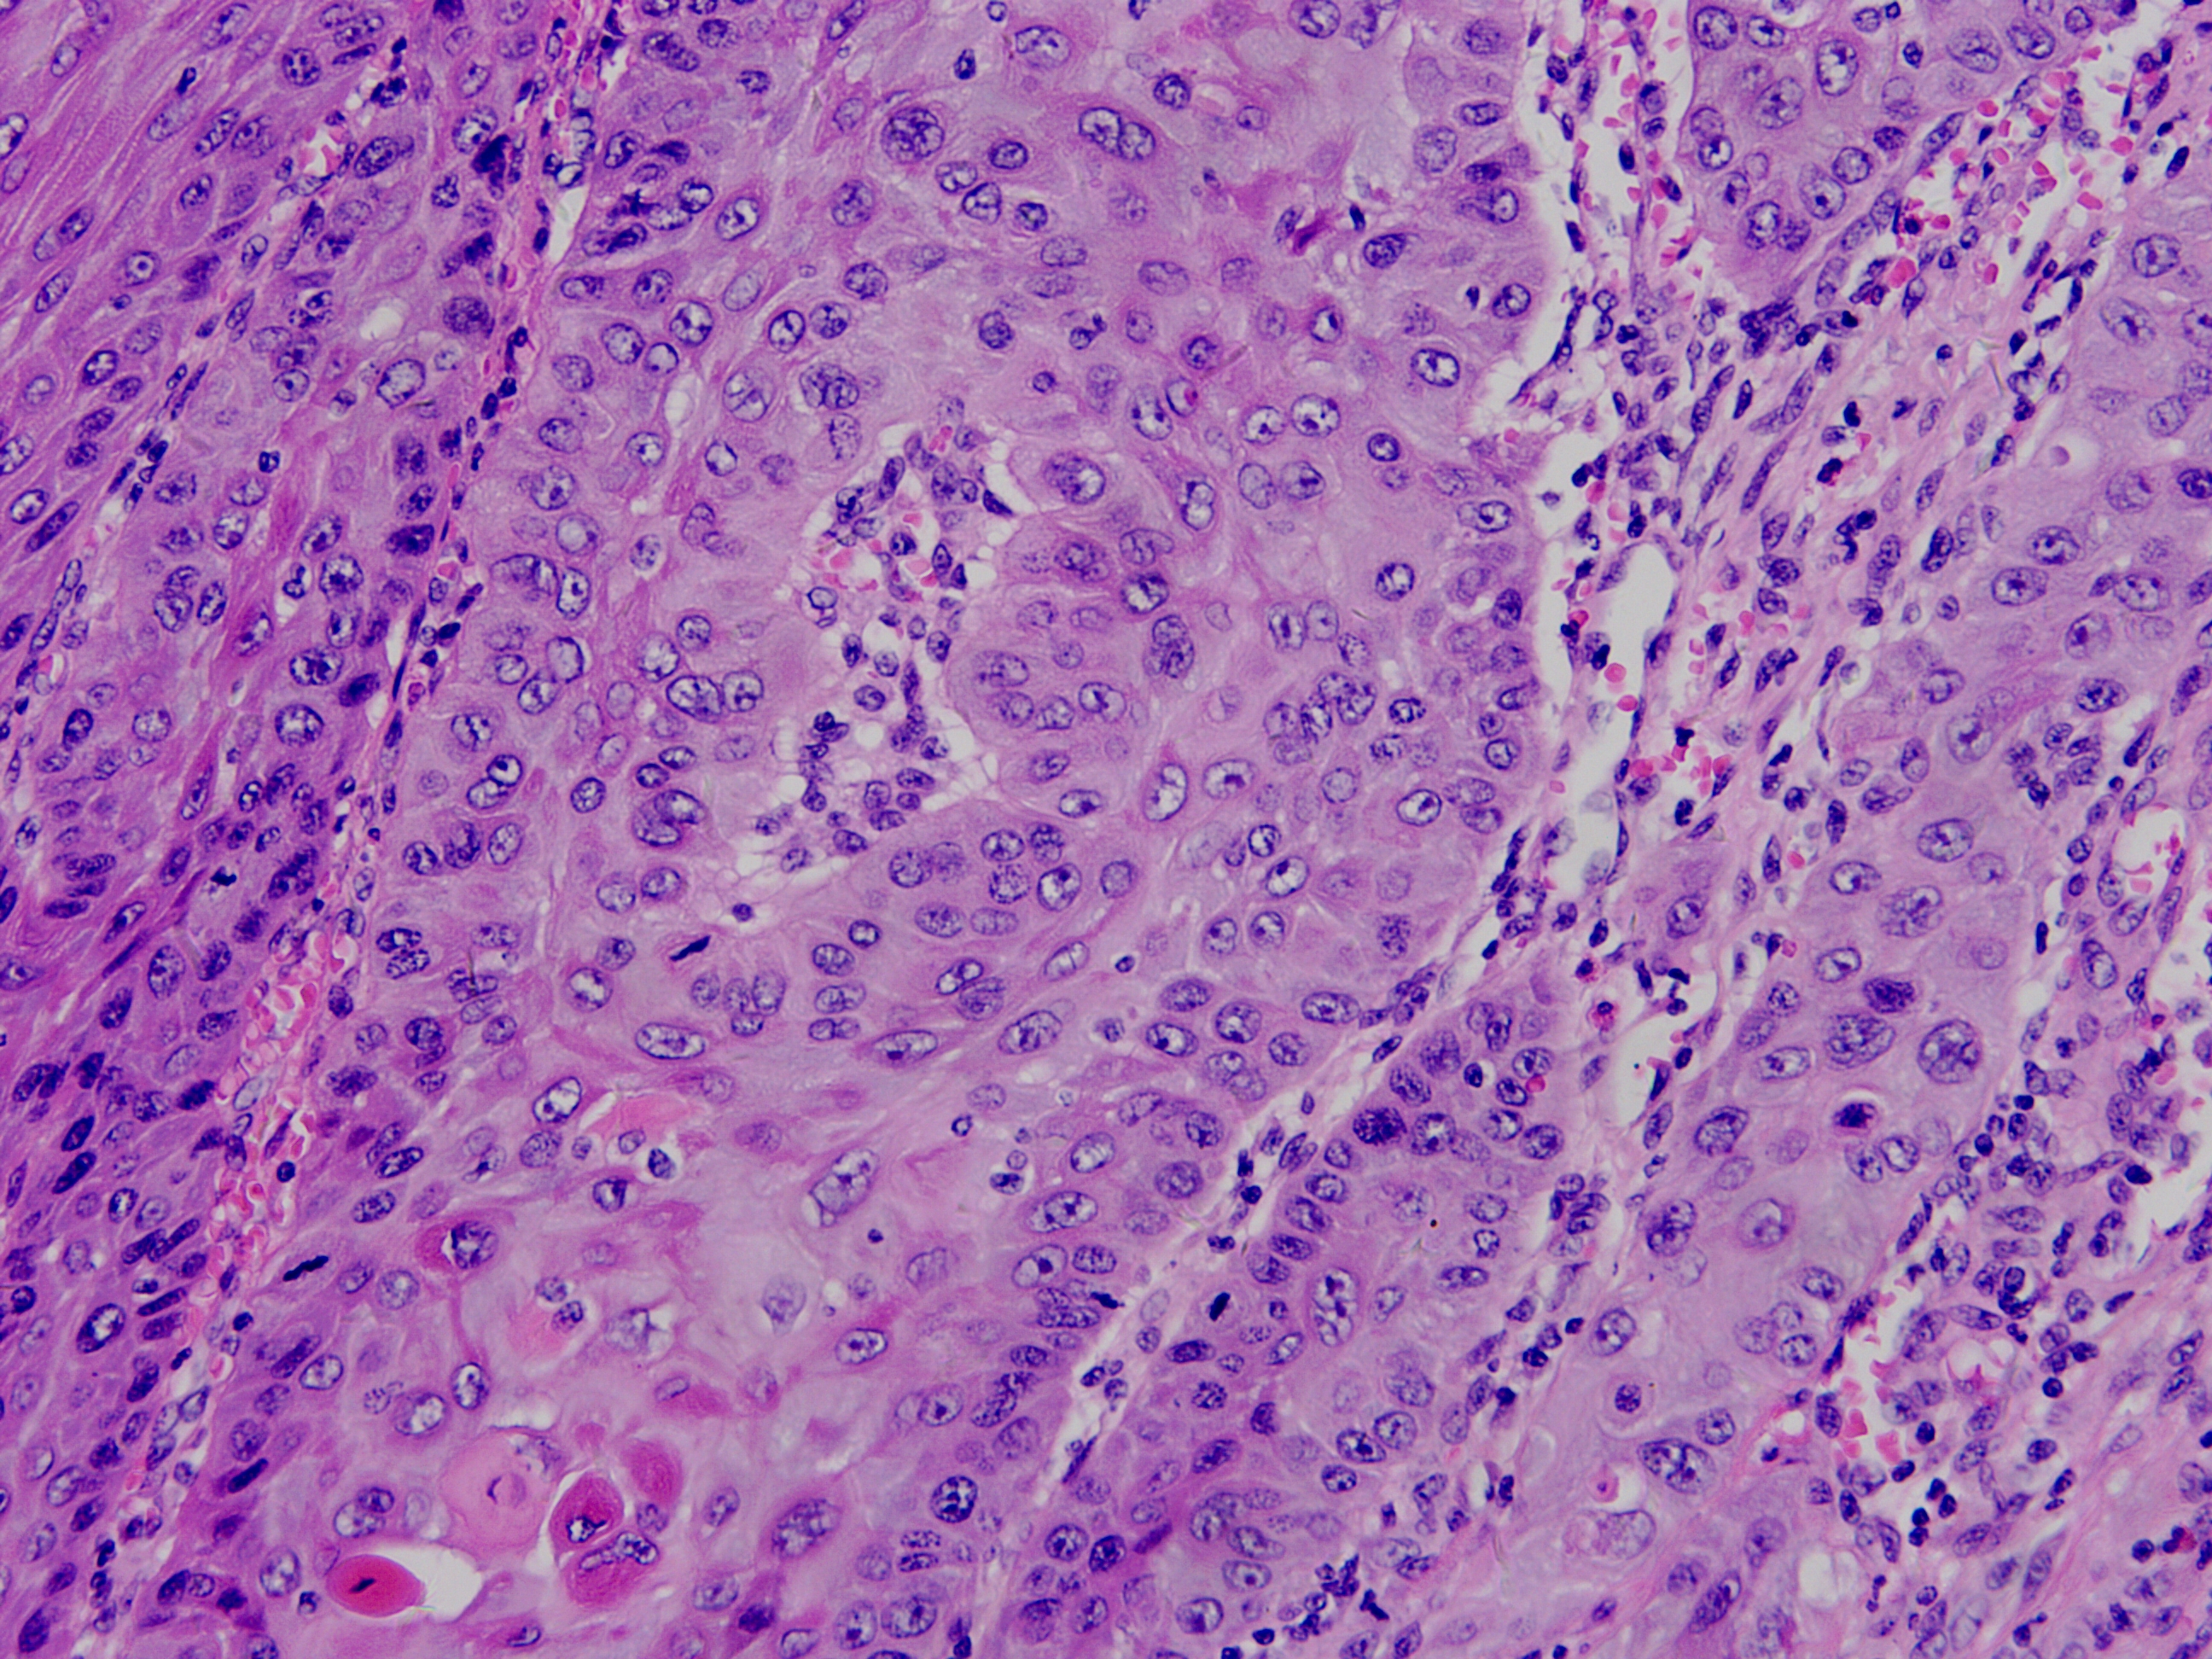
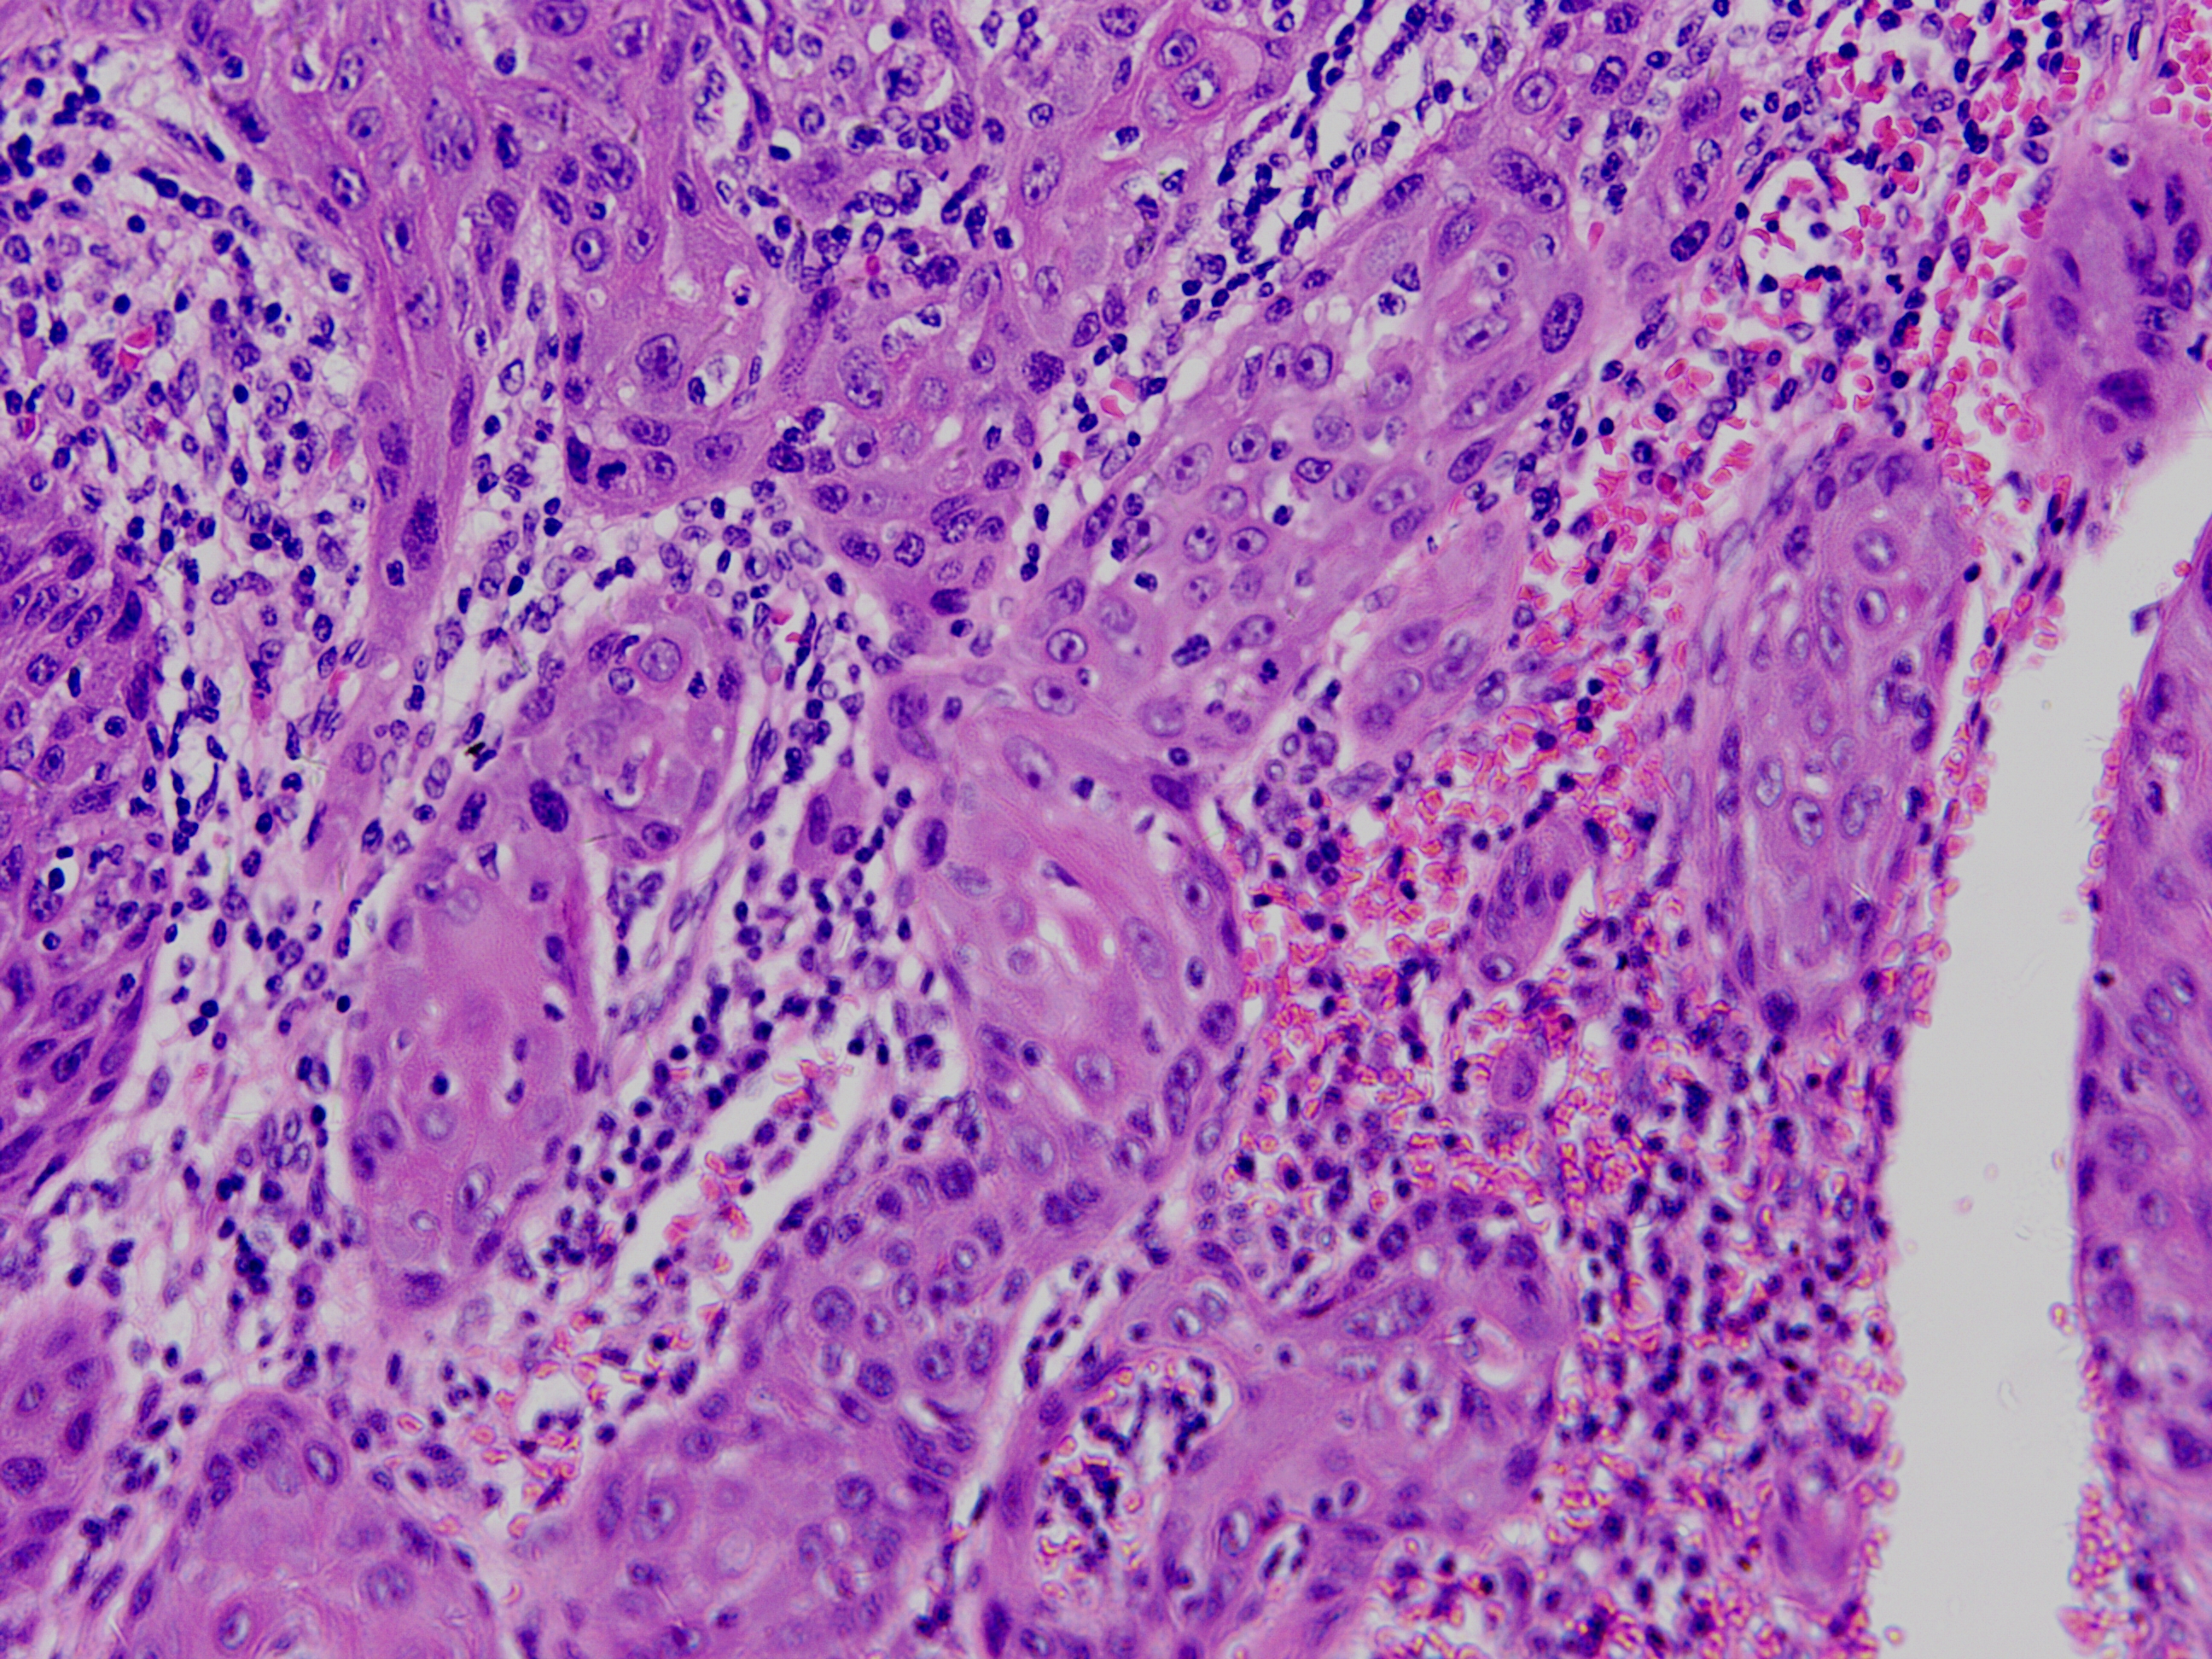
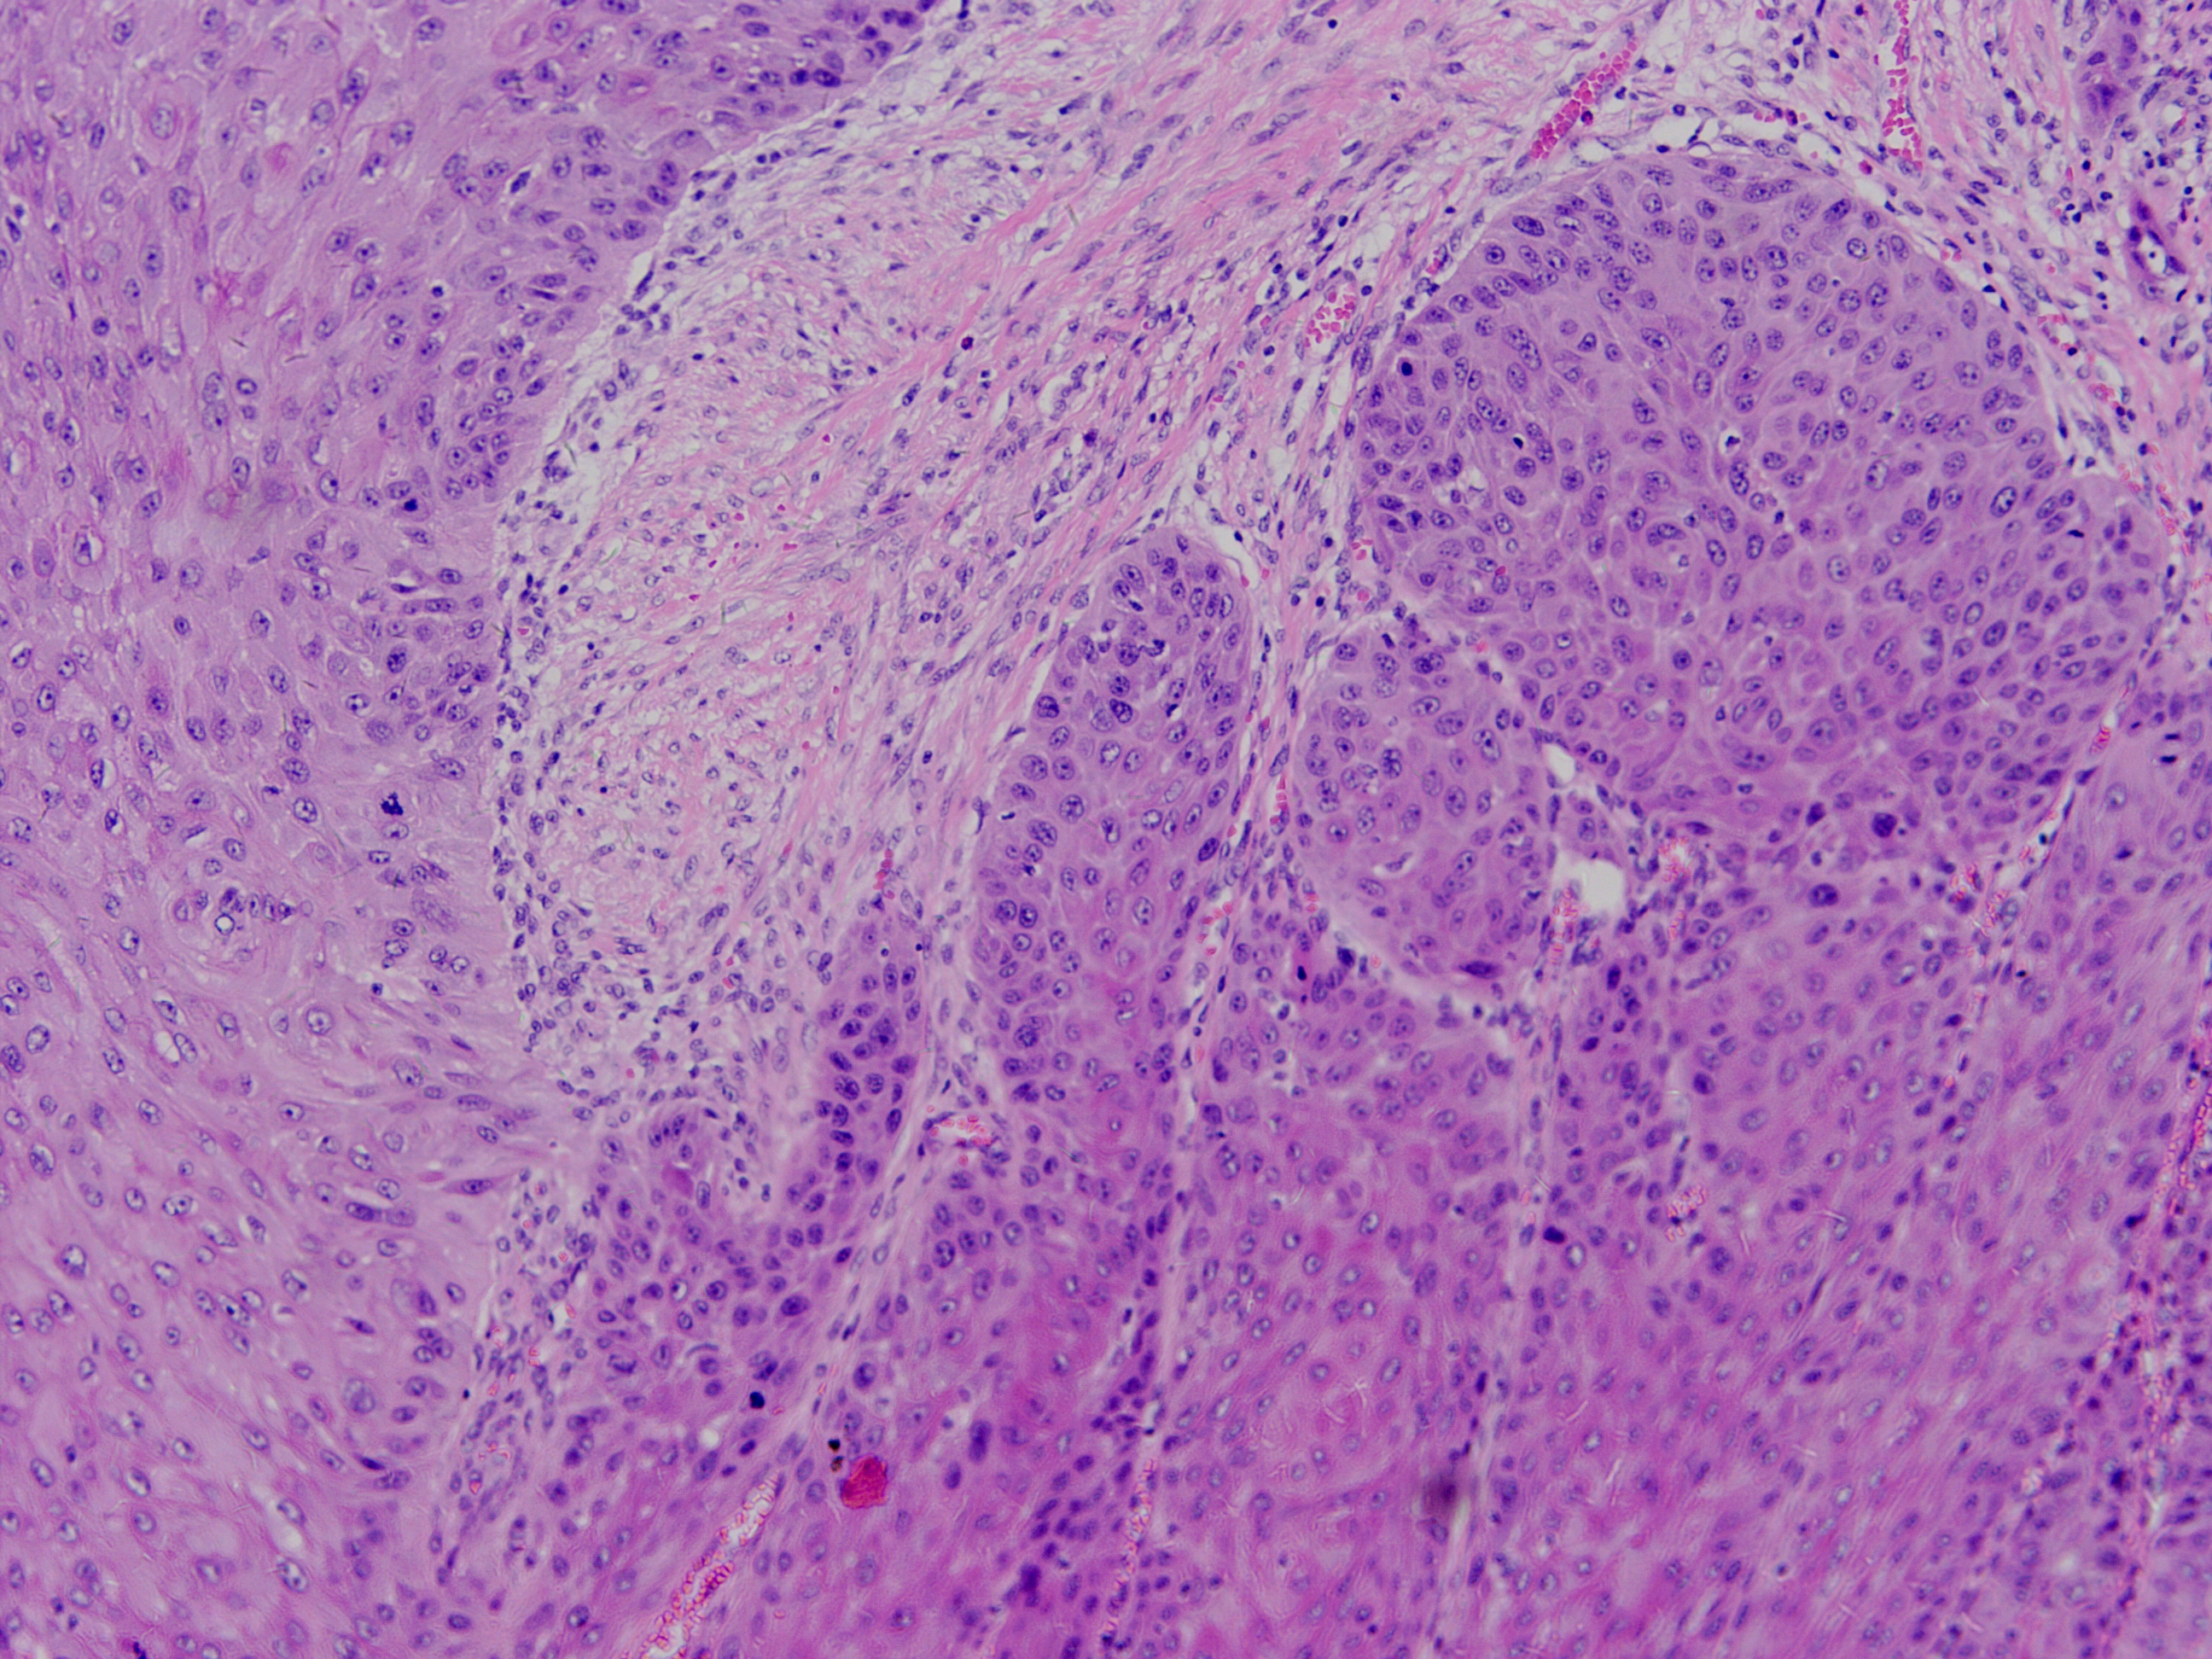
Three microscope photos: a lesion removed from the tongue, stained with H&E, showing the tumor core.
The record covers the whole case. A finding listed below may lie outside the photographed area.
The diagnosis is squamous cell carcinoma (SCC), moderately differentiated. No evidence of perineural invasion, vascular invasion or metastasis to head and neck lymph nodes is recorded. The record gives the resection margin as negative.